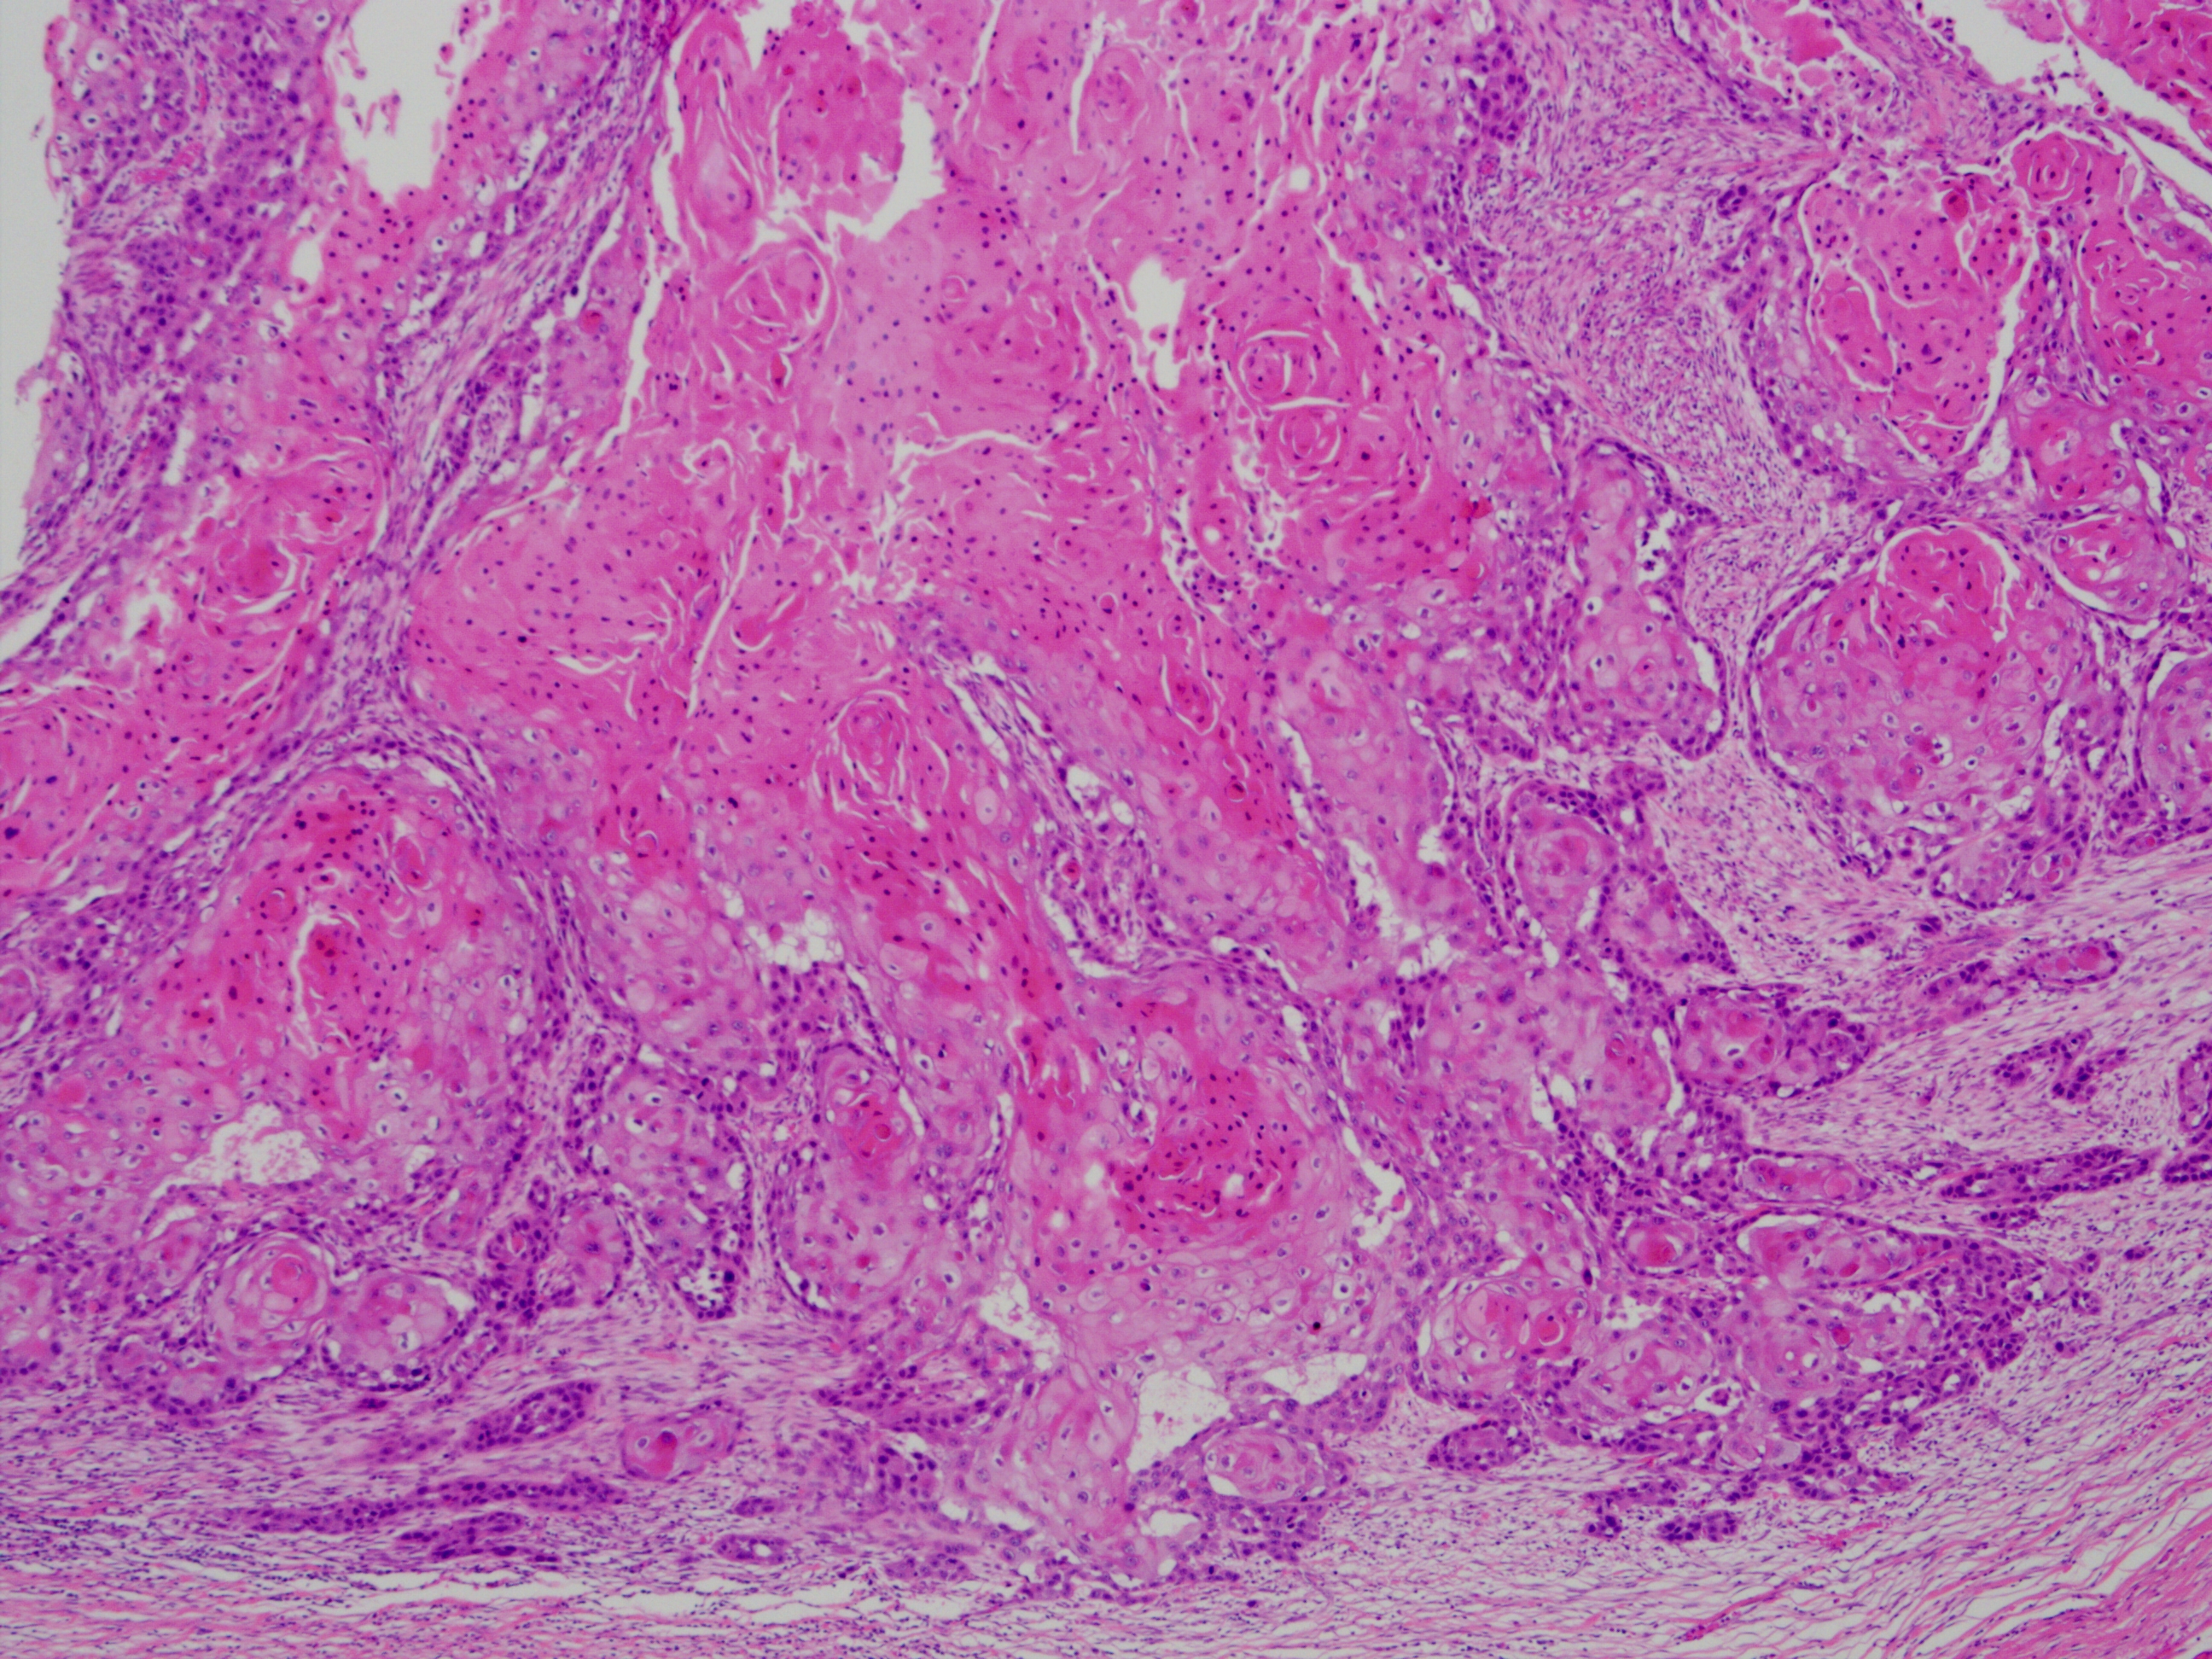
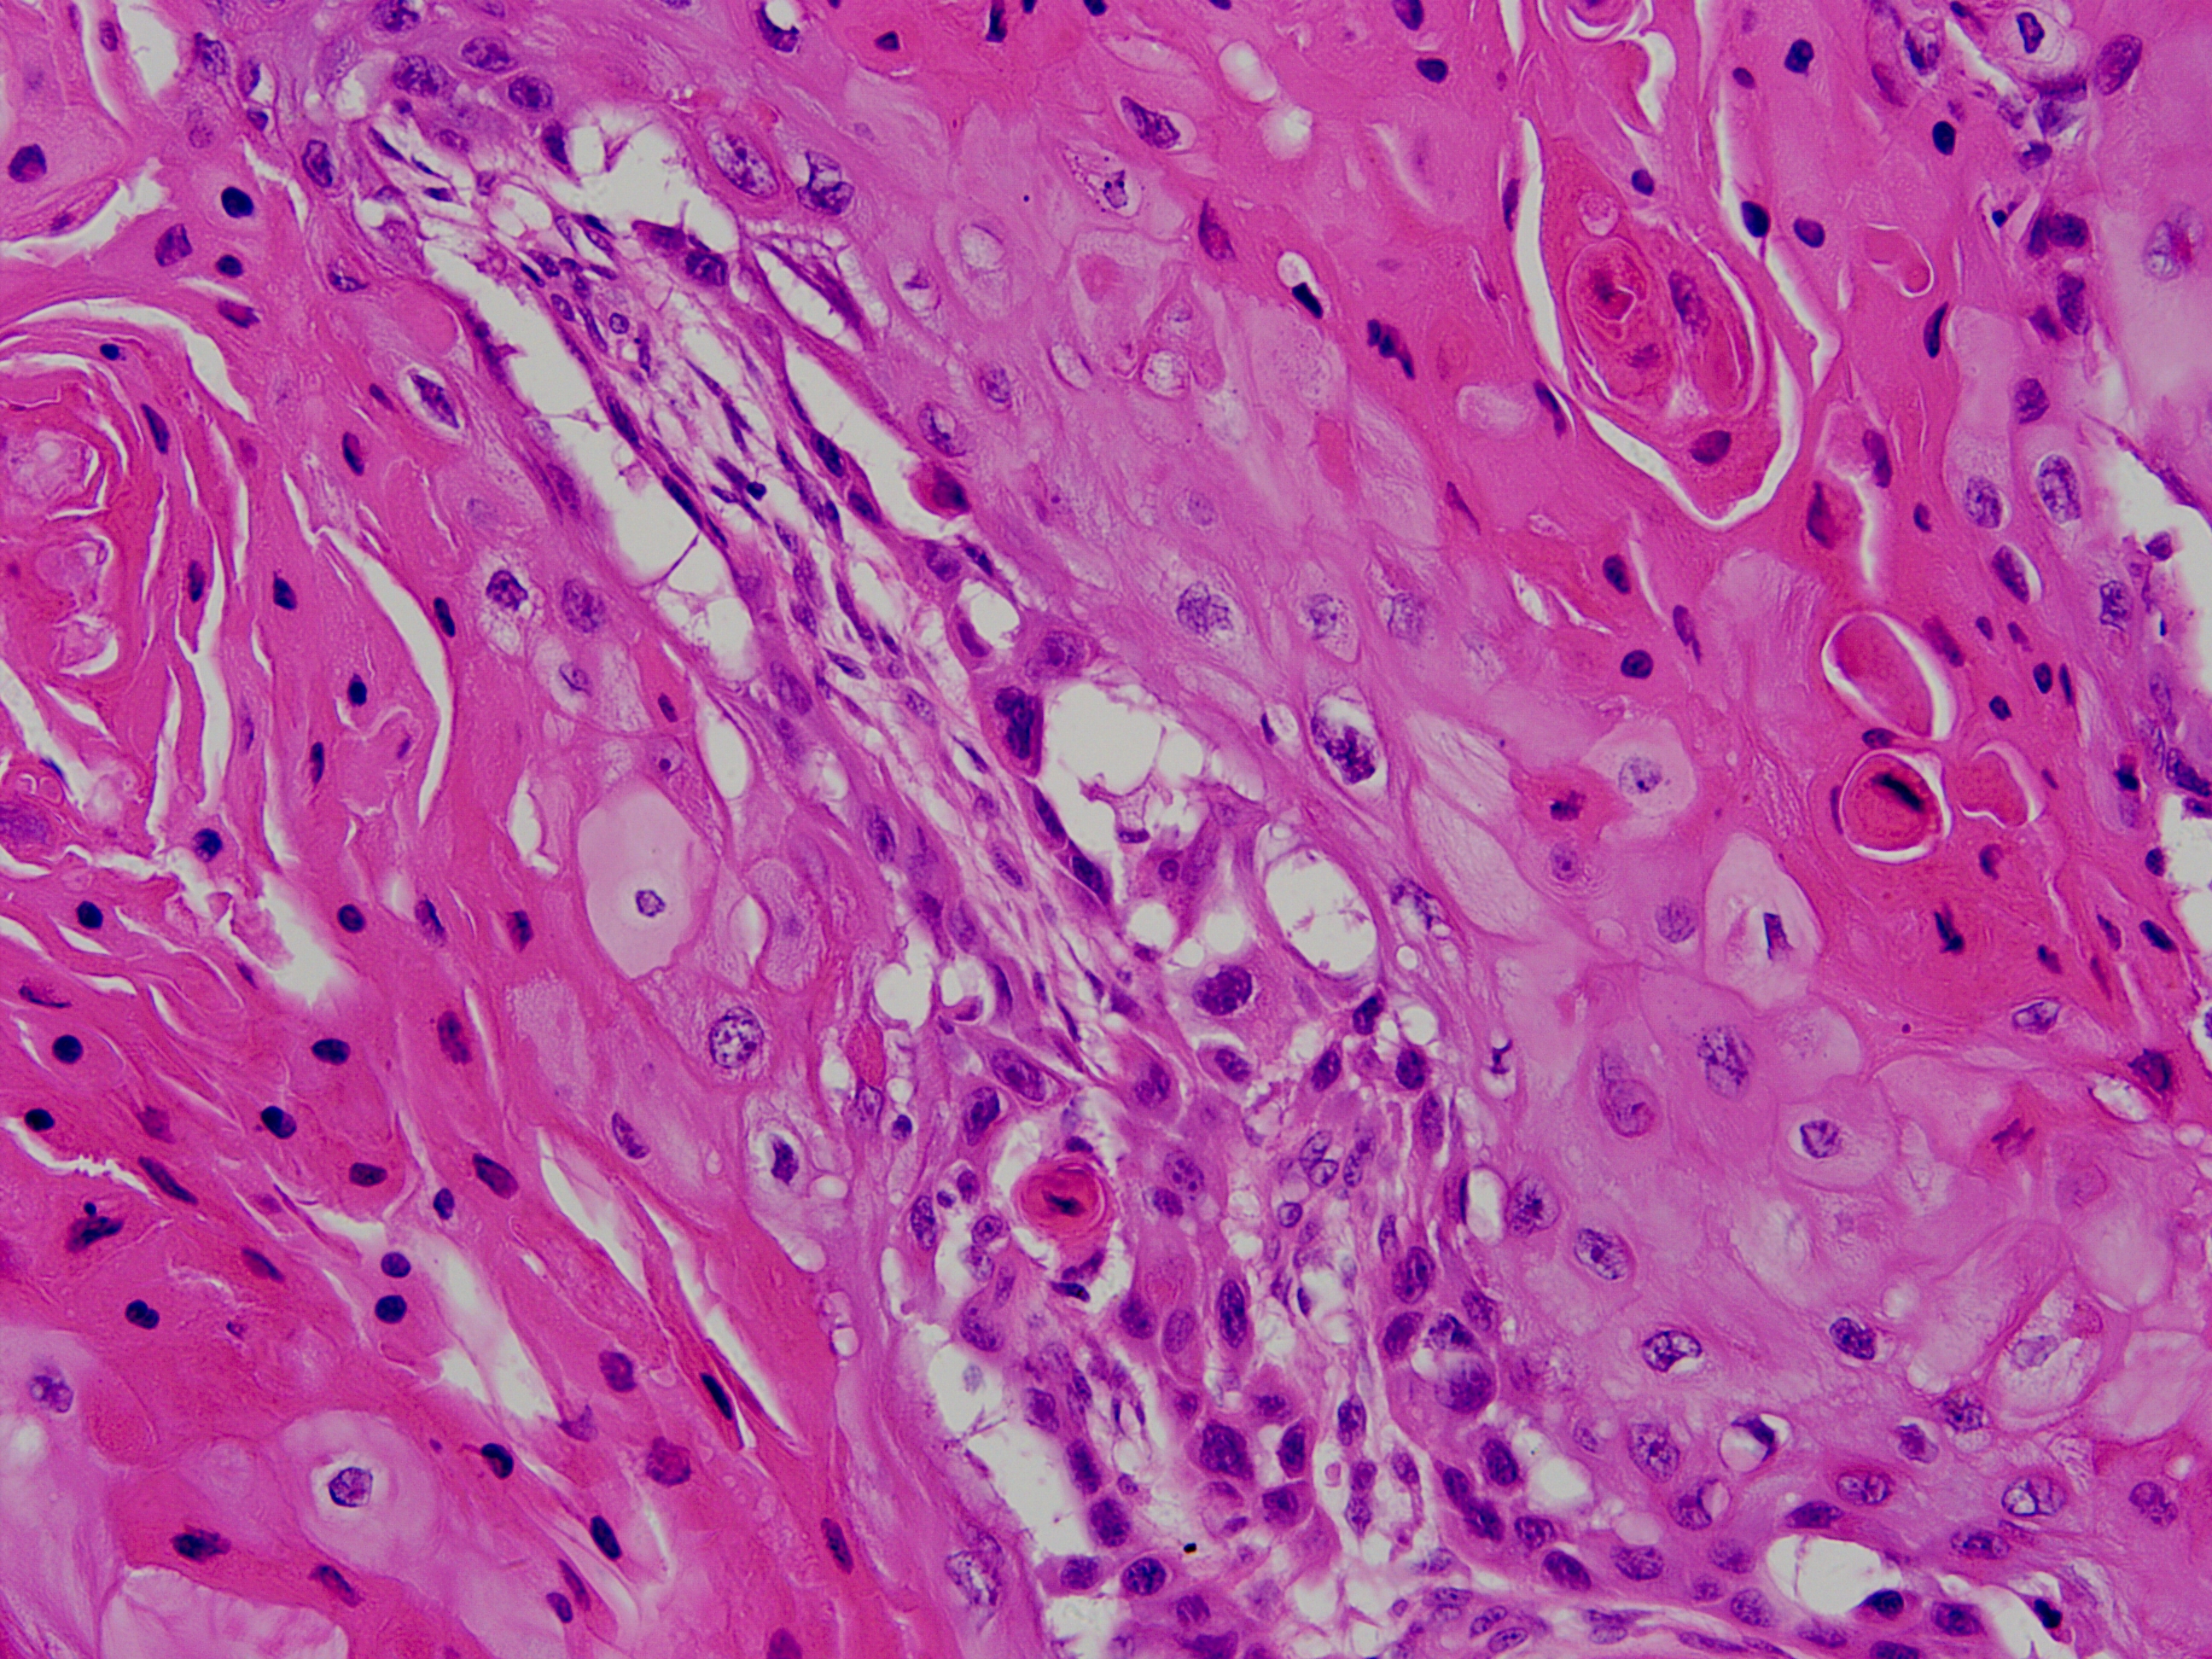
H&E section from the tongue showing the core of the tumor.
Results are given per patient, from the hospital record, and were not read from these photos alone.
The recorded diagnosis is well differentiated squamous cell carcinoma (G1). The record notes regional lymph node metastasis. The record shows no vascular invasion or perineural invasion. The record gives the resection margin as clear of tumor.